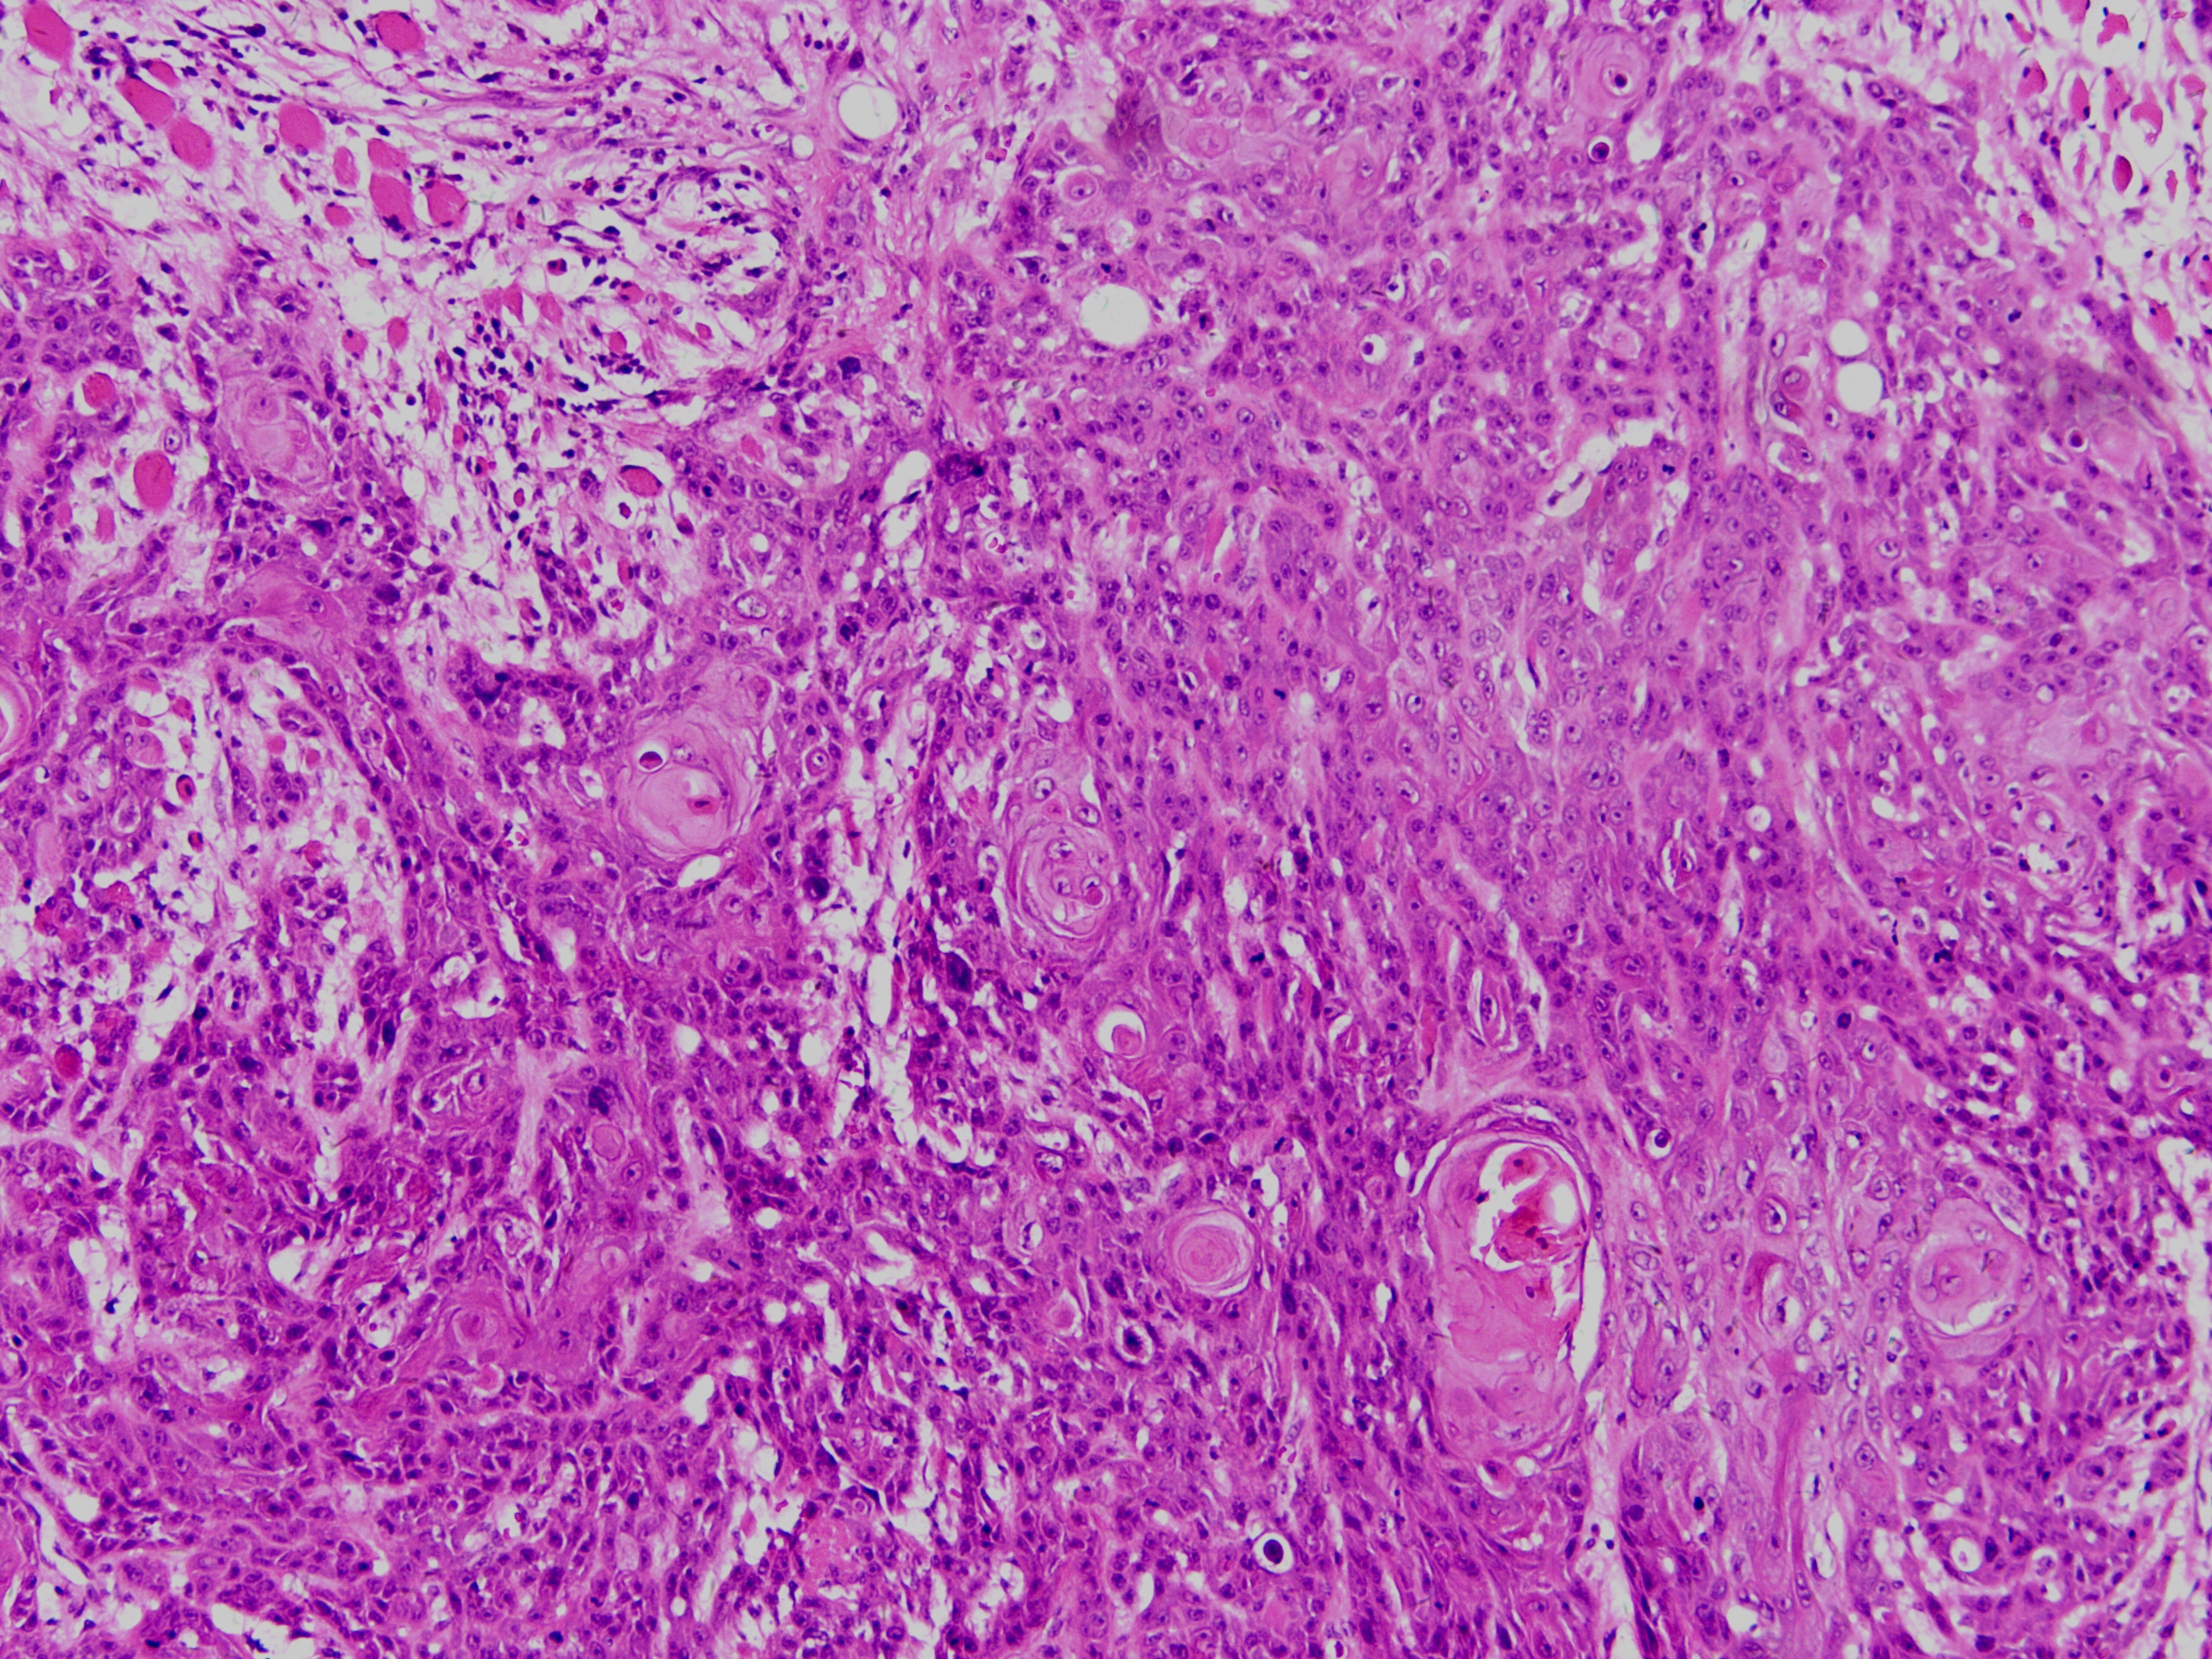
(H&E, 10x objective)
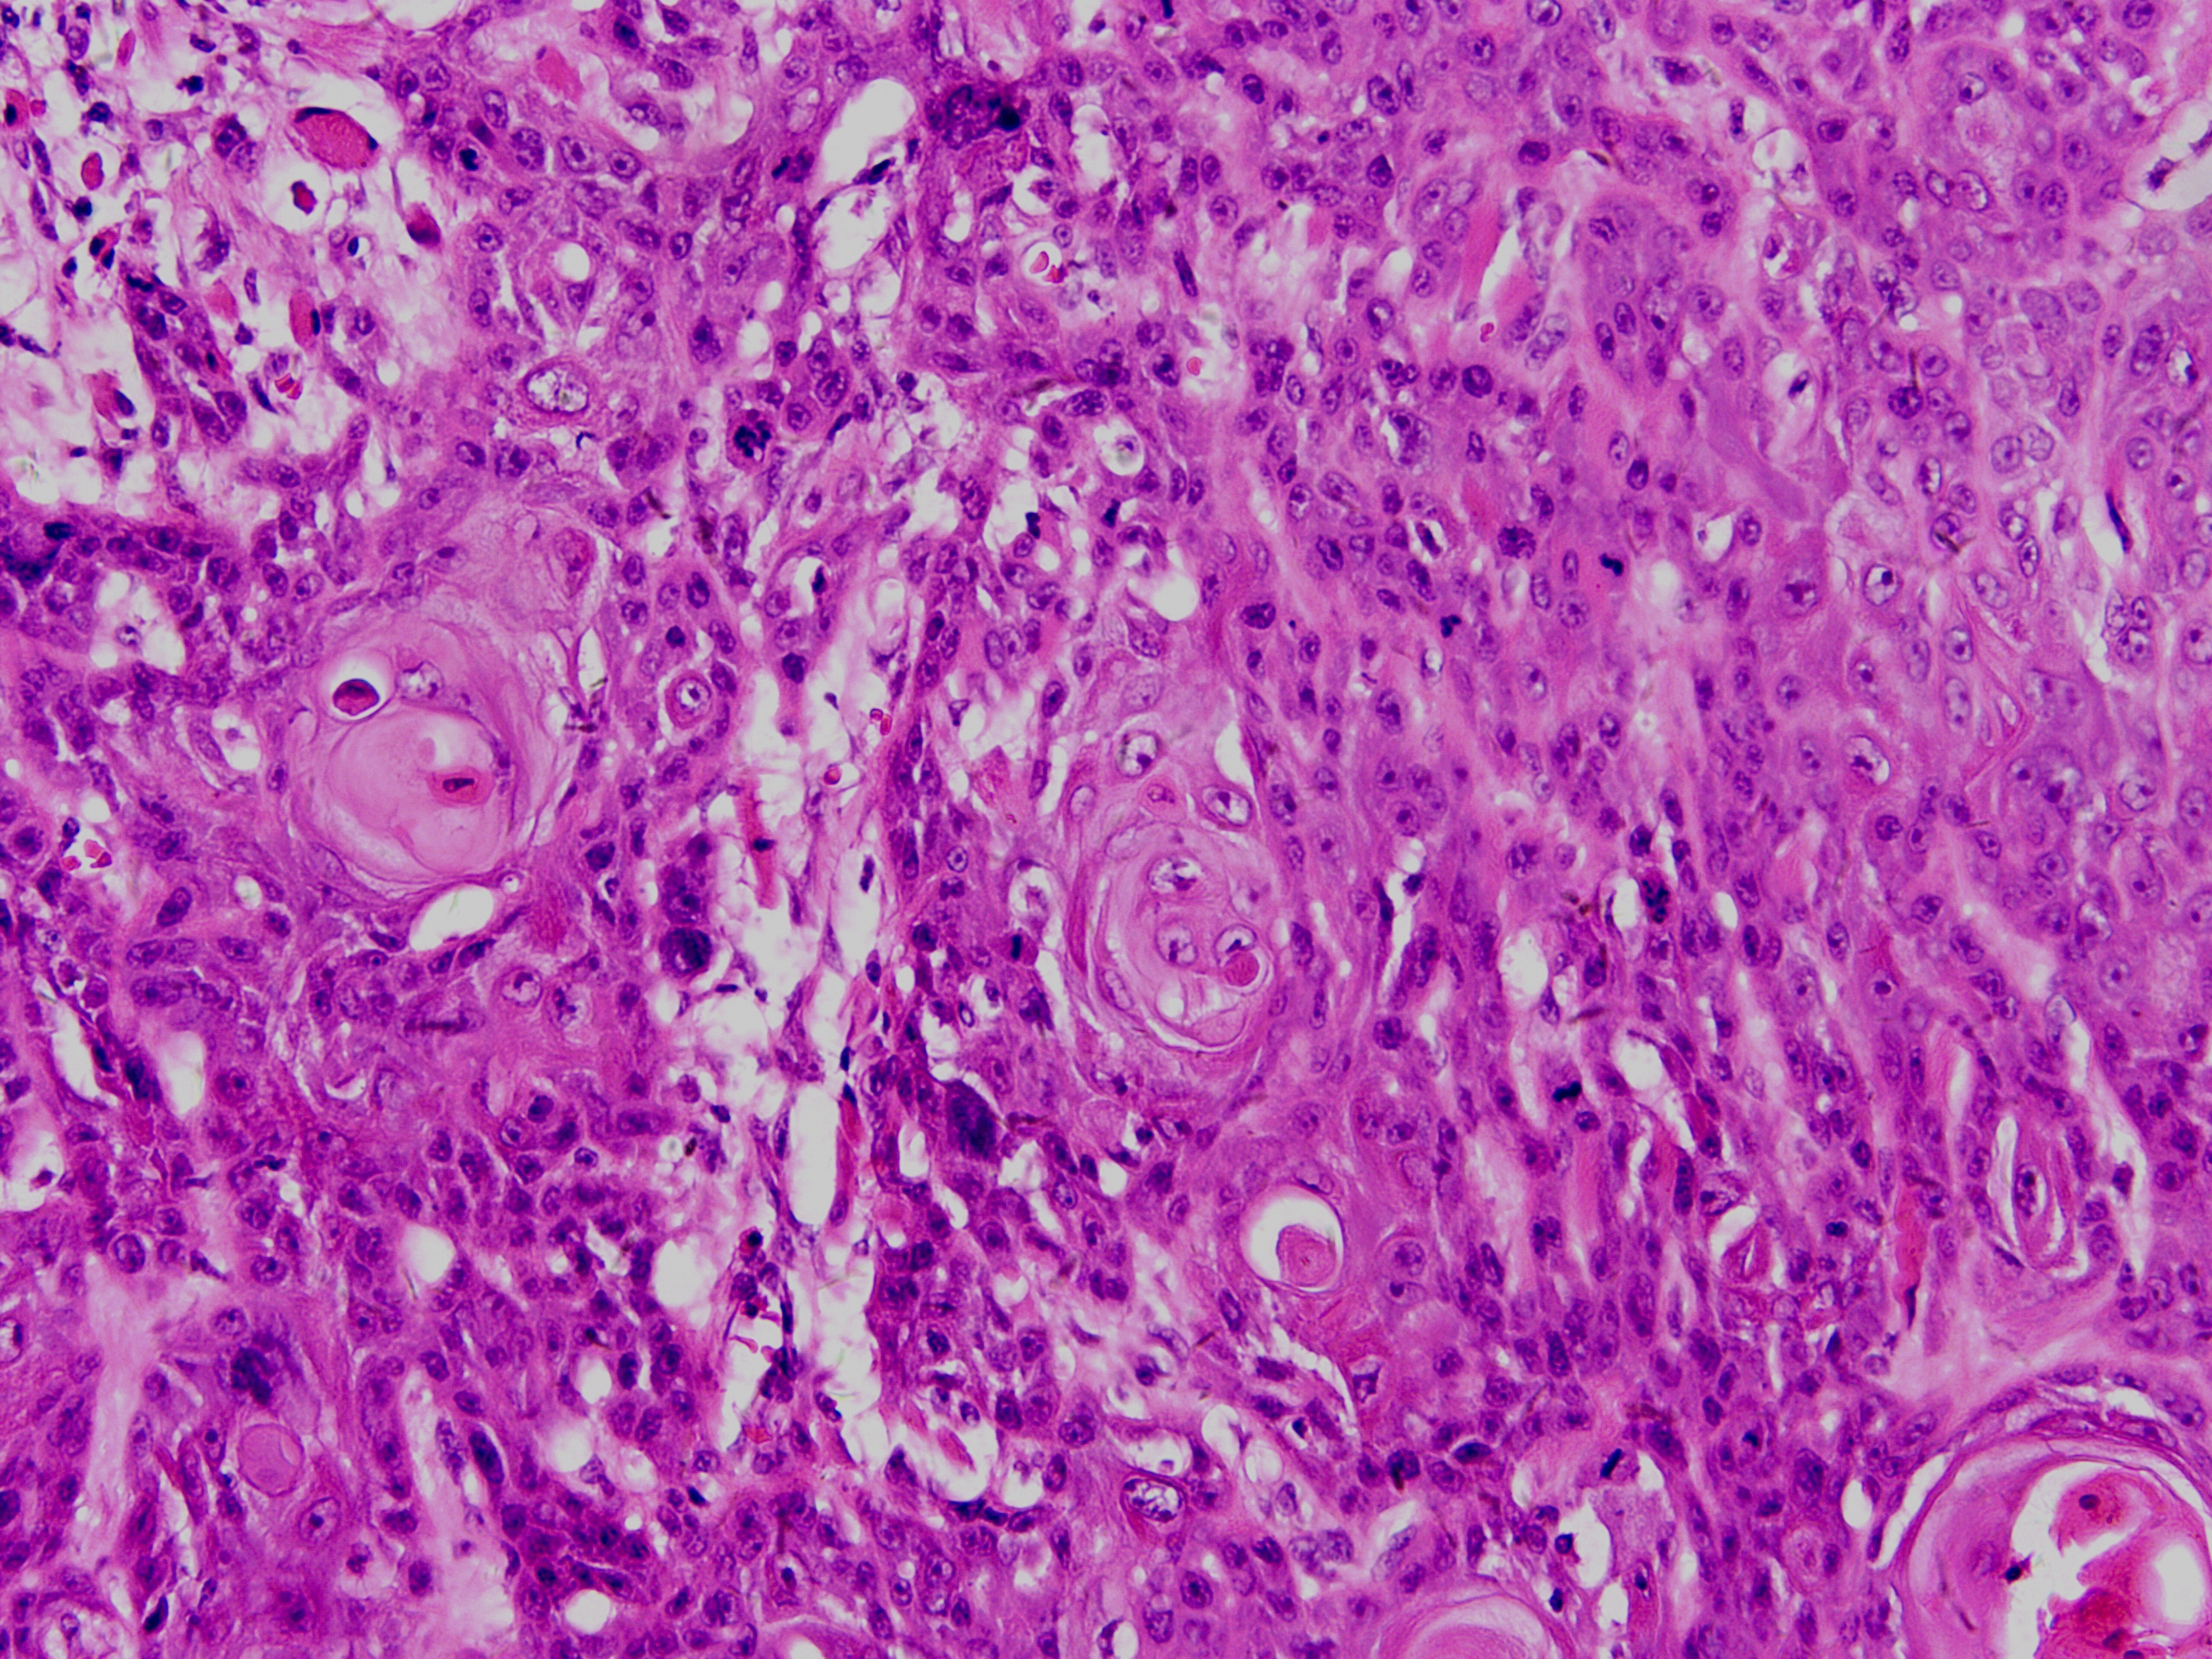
(H&E, 20x objective)
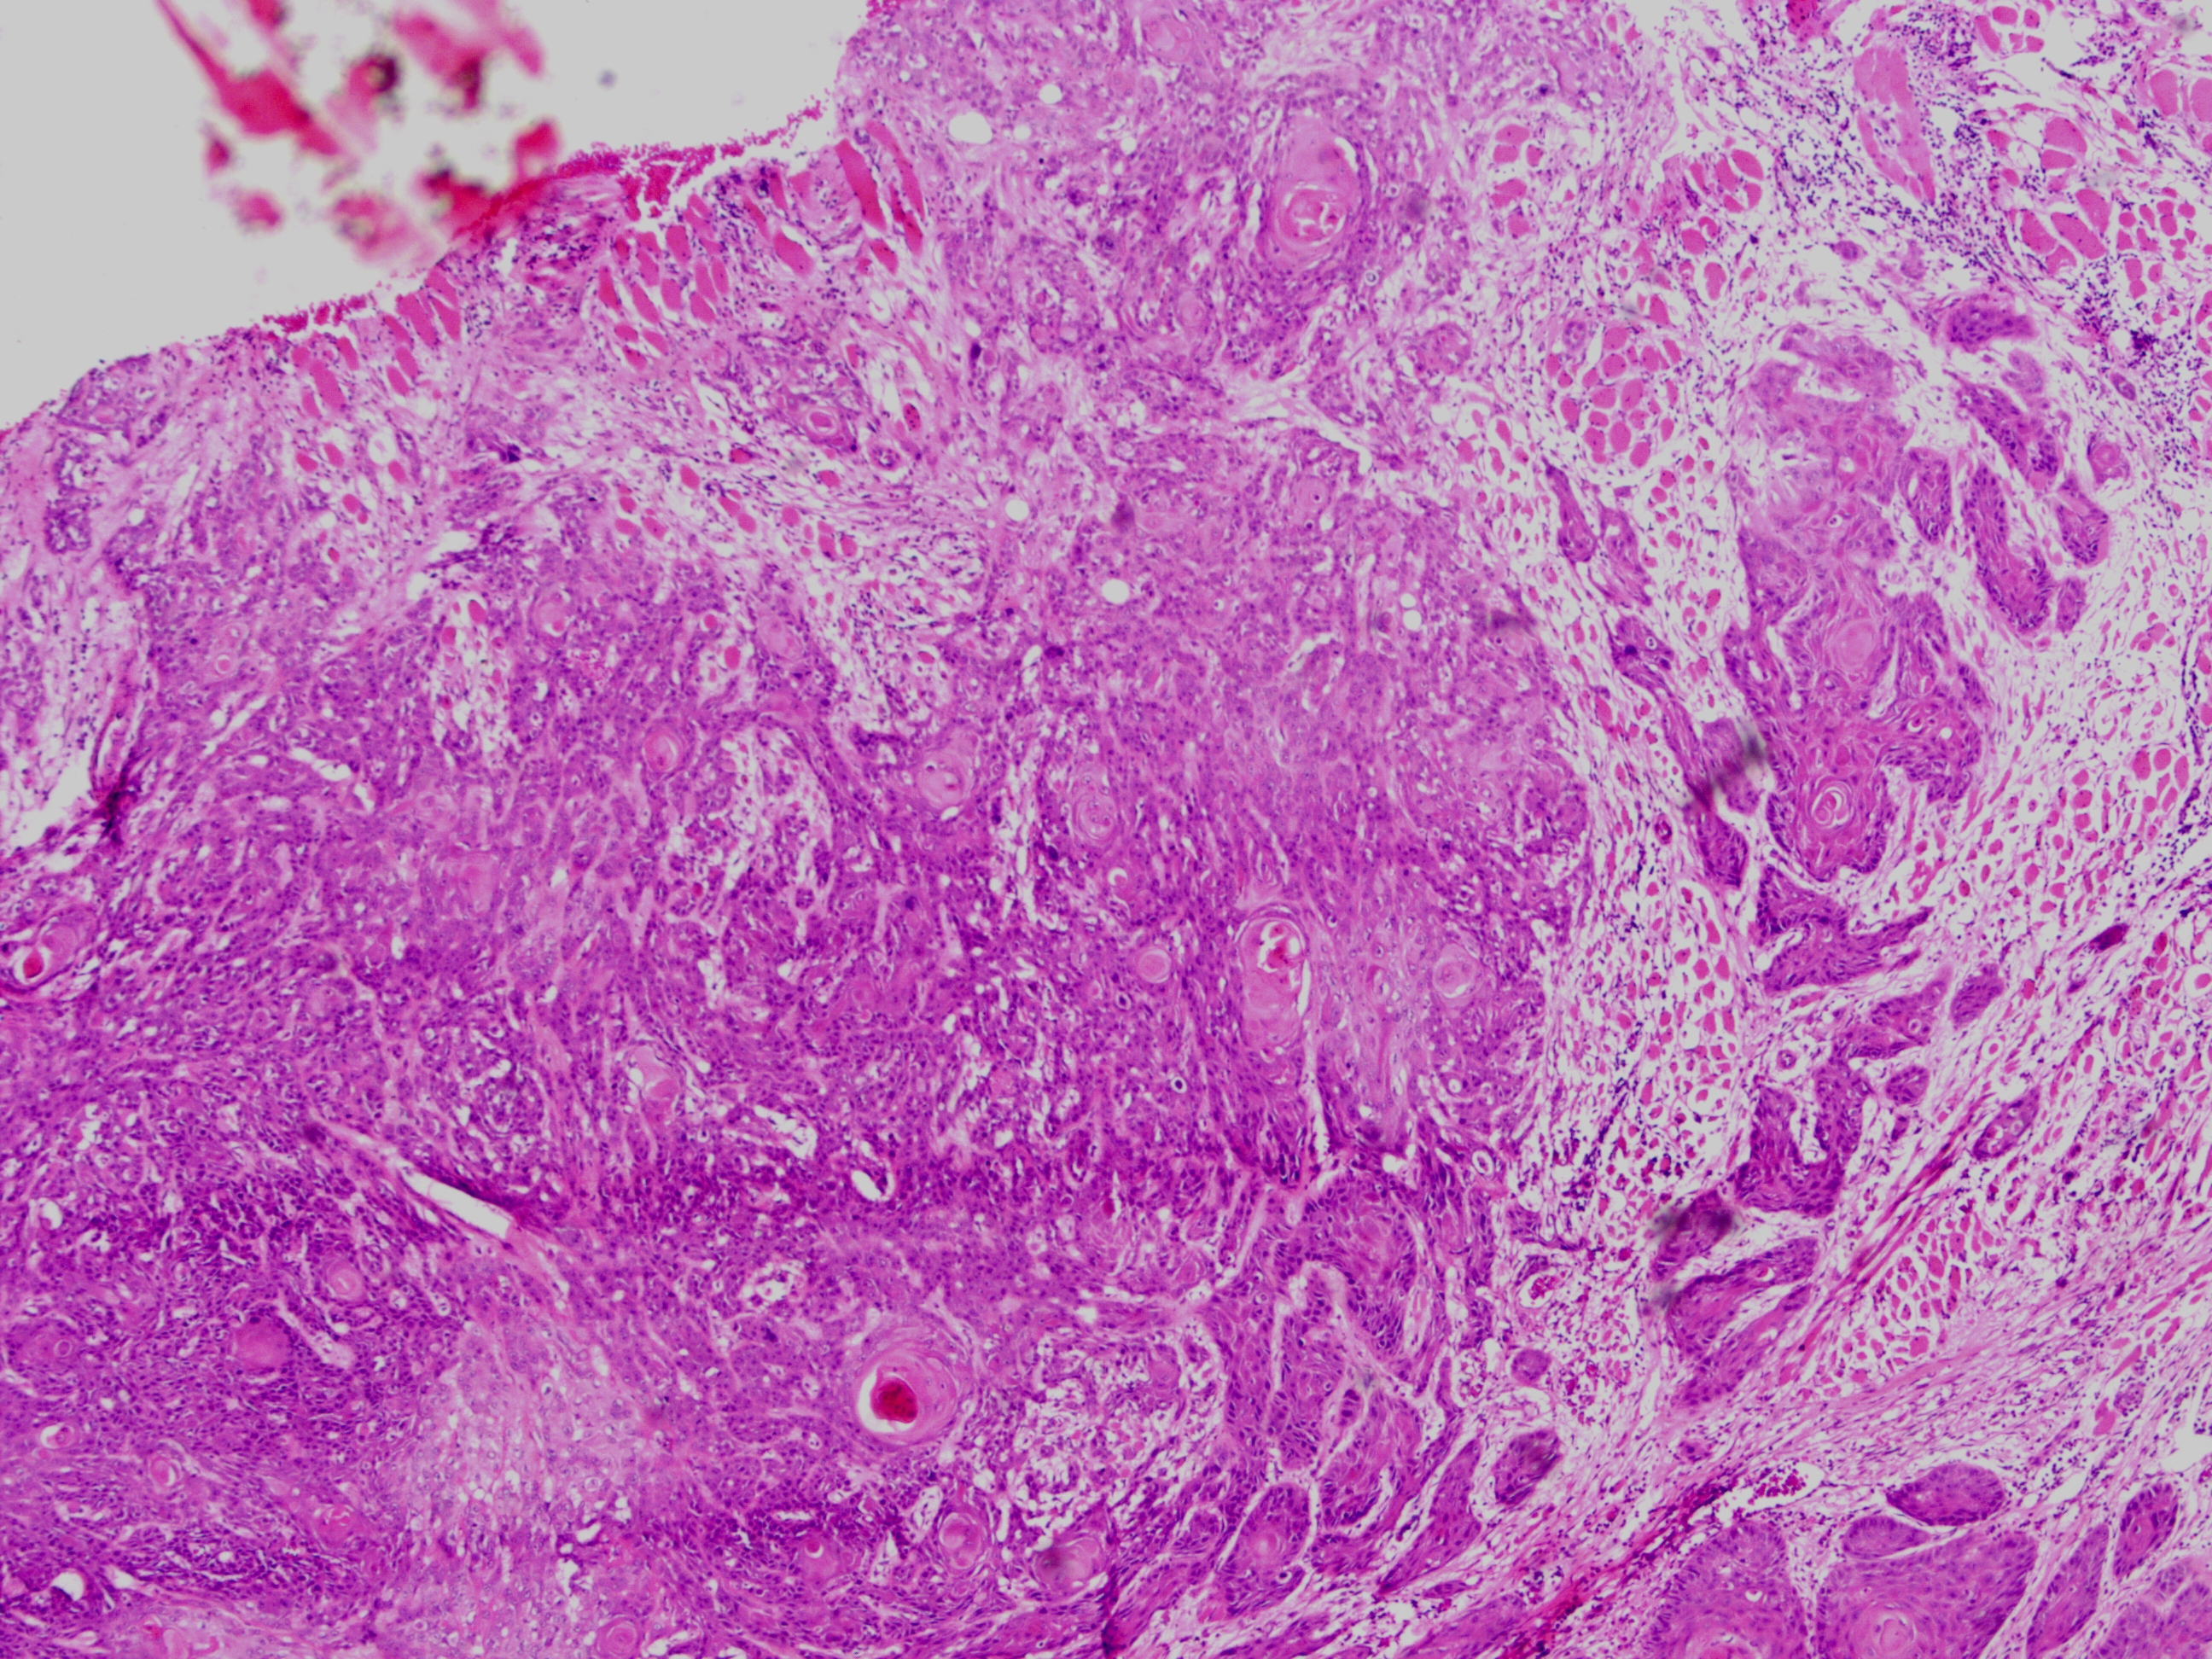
(H&E, 4x objective)
Histology of a lesion of the tongue (H&E). The pathologist photographed the center of the lesion.
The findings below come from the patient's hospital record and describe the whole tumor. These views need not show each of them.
Pathology gave a diagnosis of squamous cell carcinoma (SCC), moderately differentiated. Recorded findings include lymph node metastasis. No evidence of perineural invasion or vascular invasion is recorded. The surgical margin was clear of tumor.